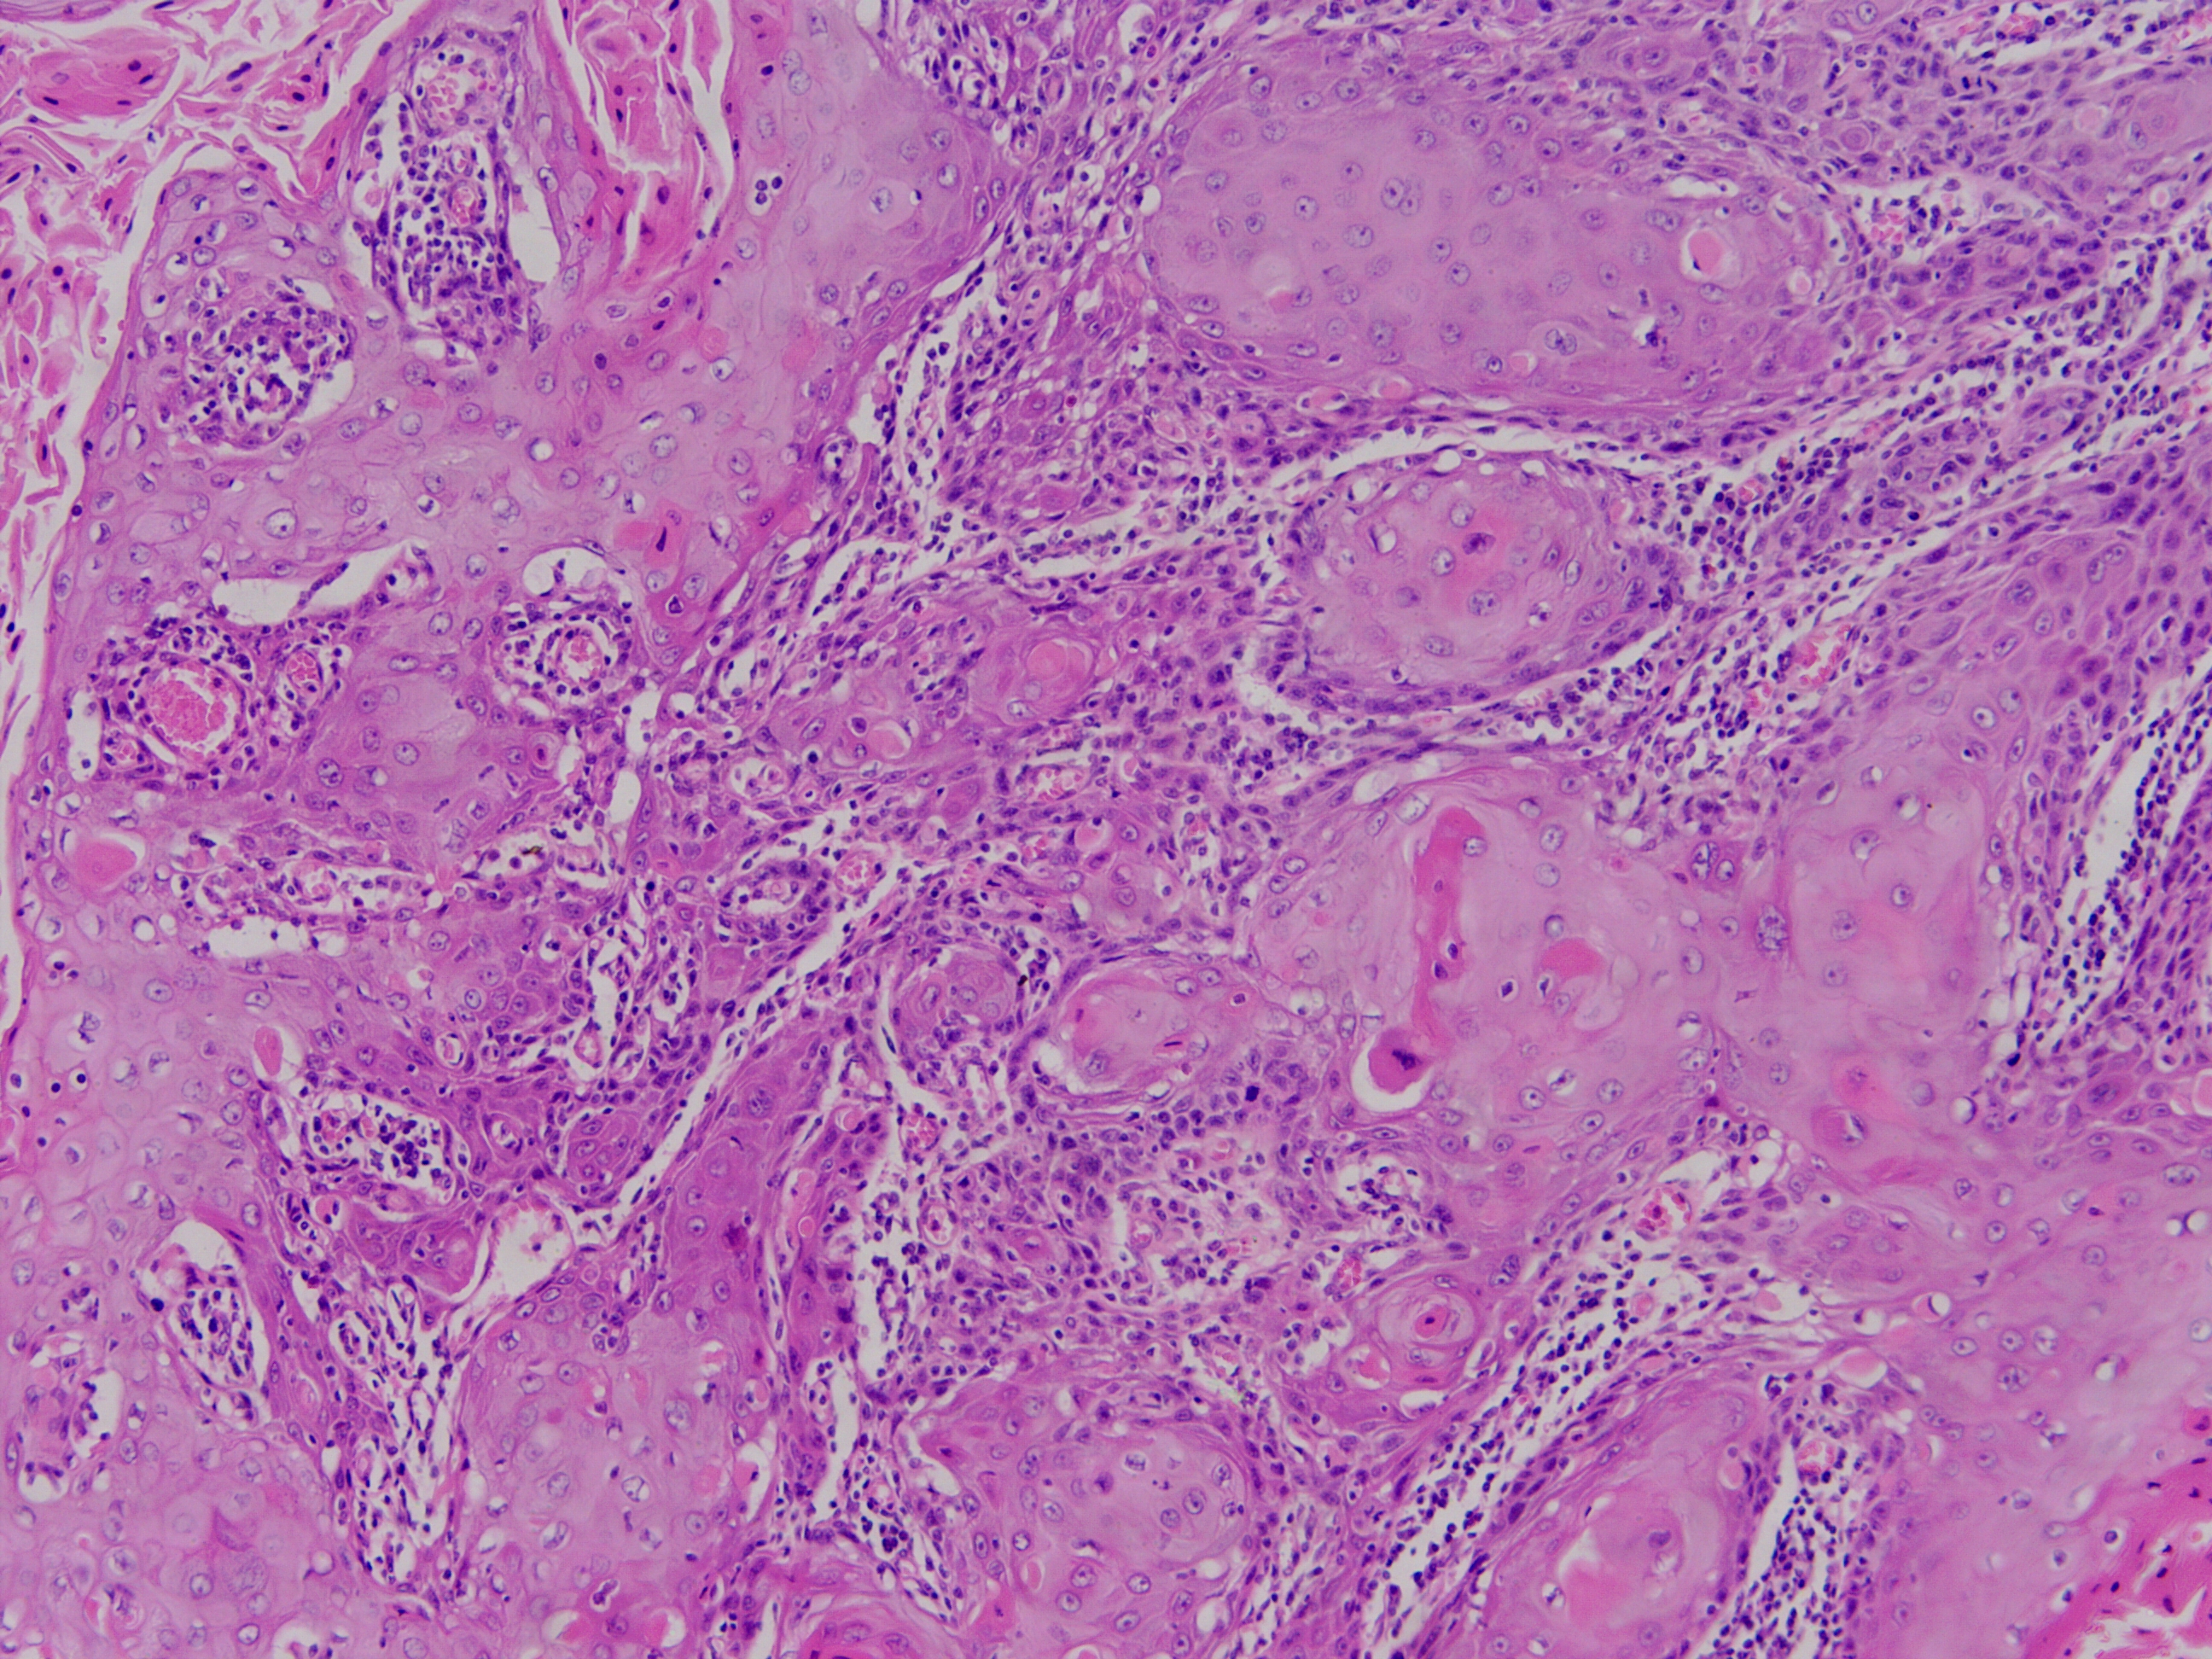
View 1: 10x objective.
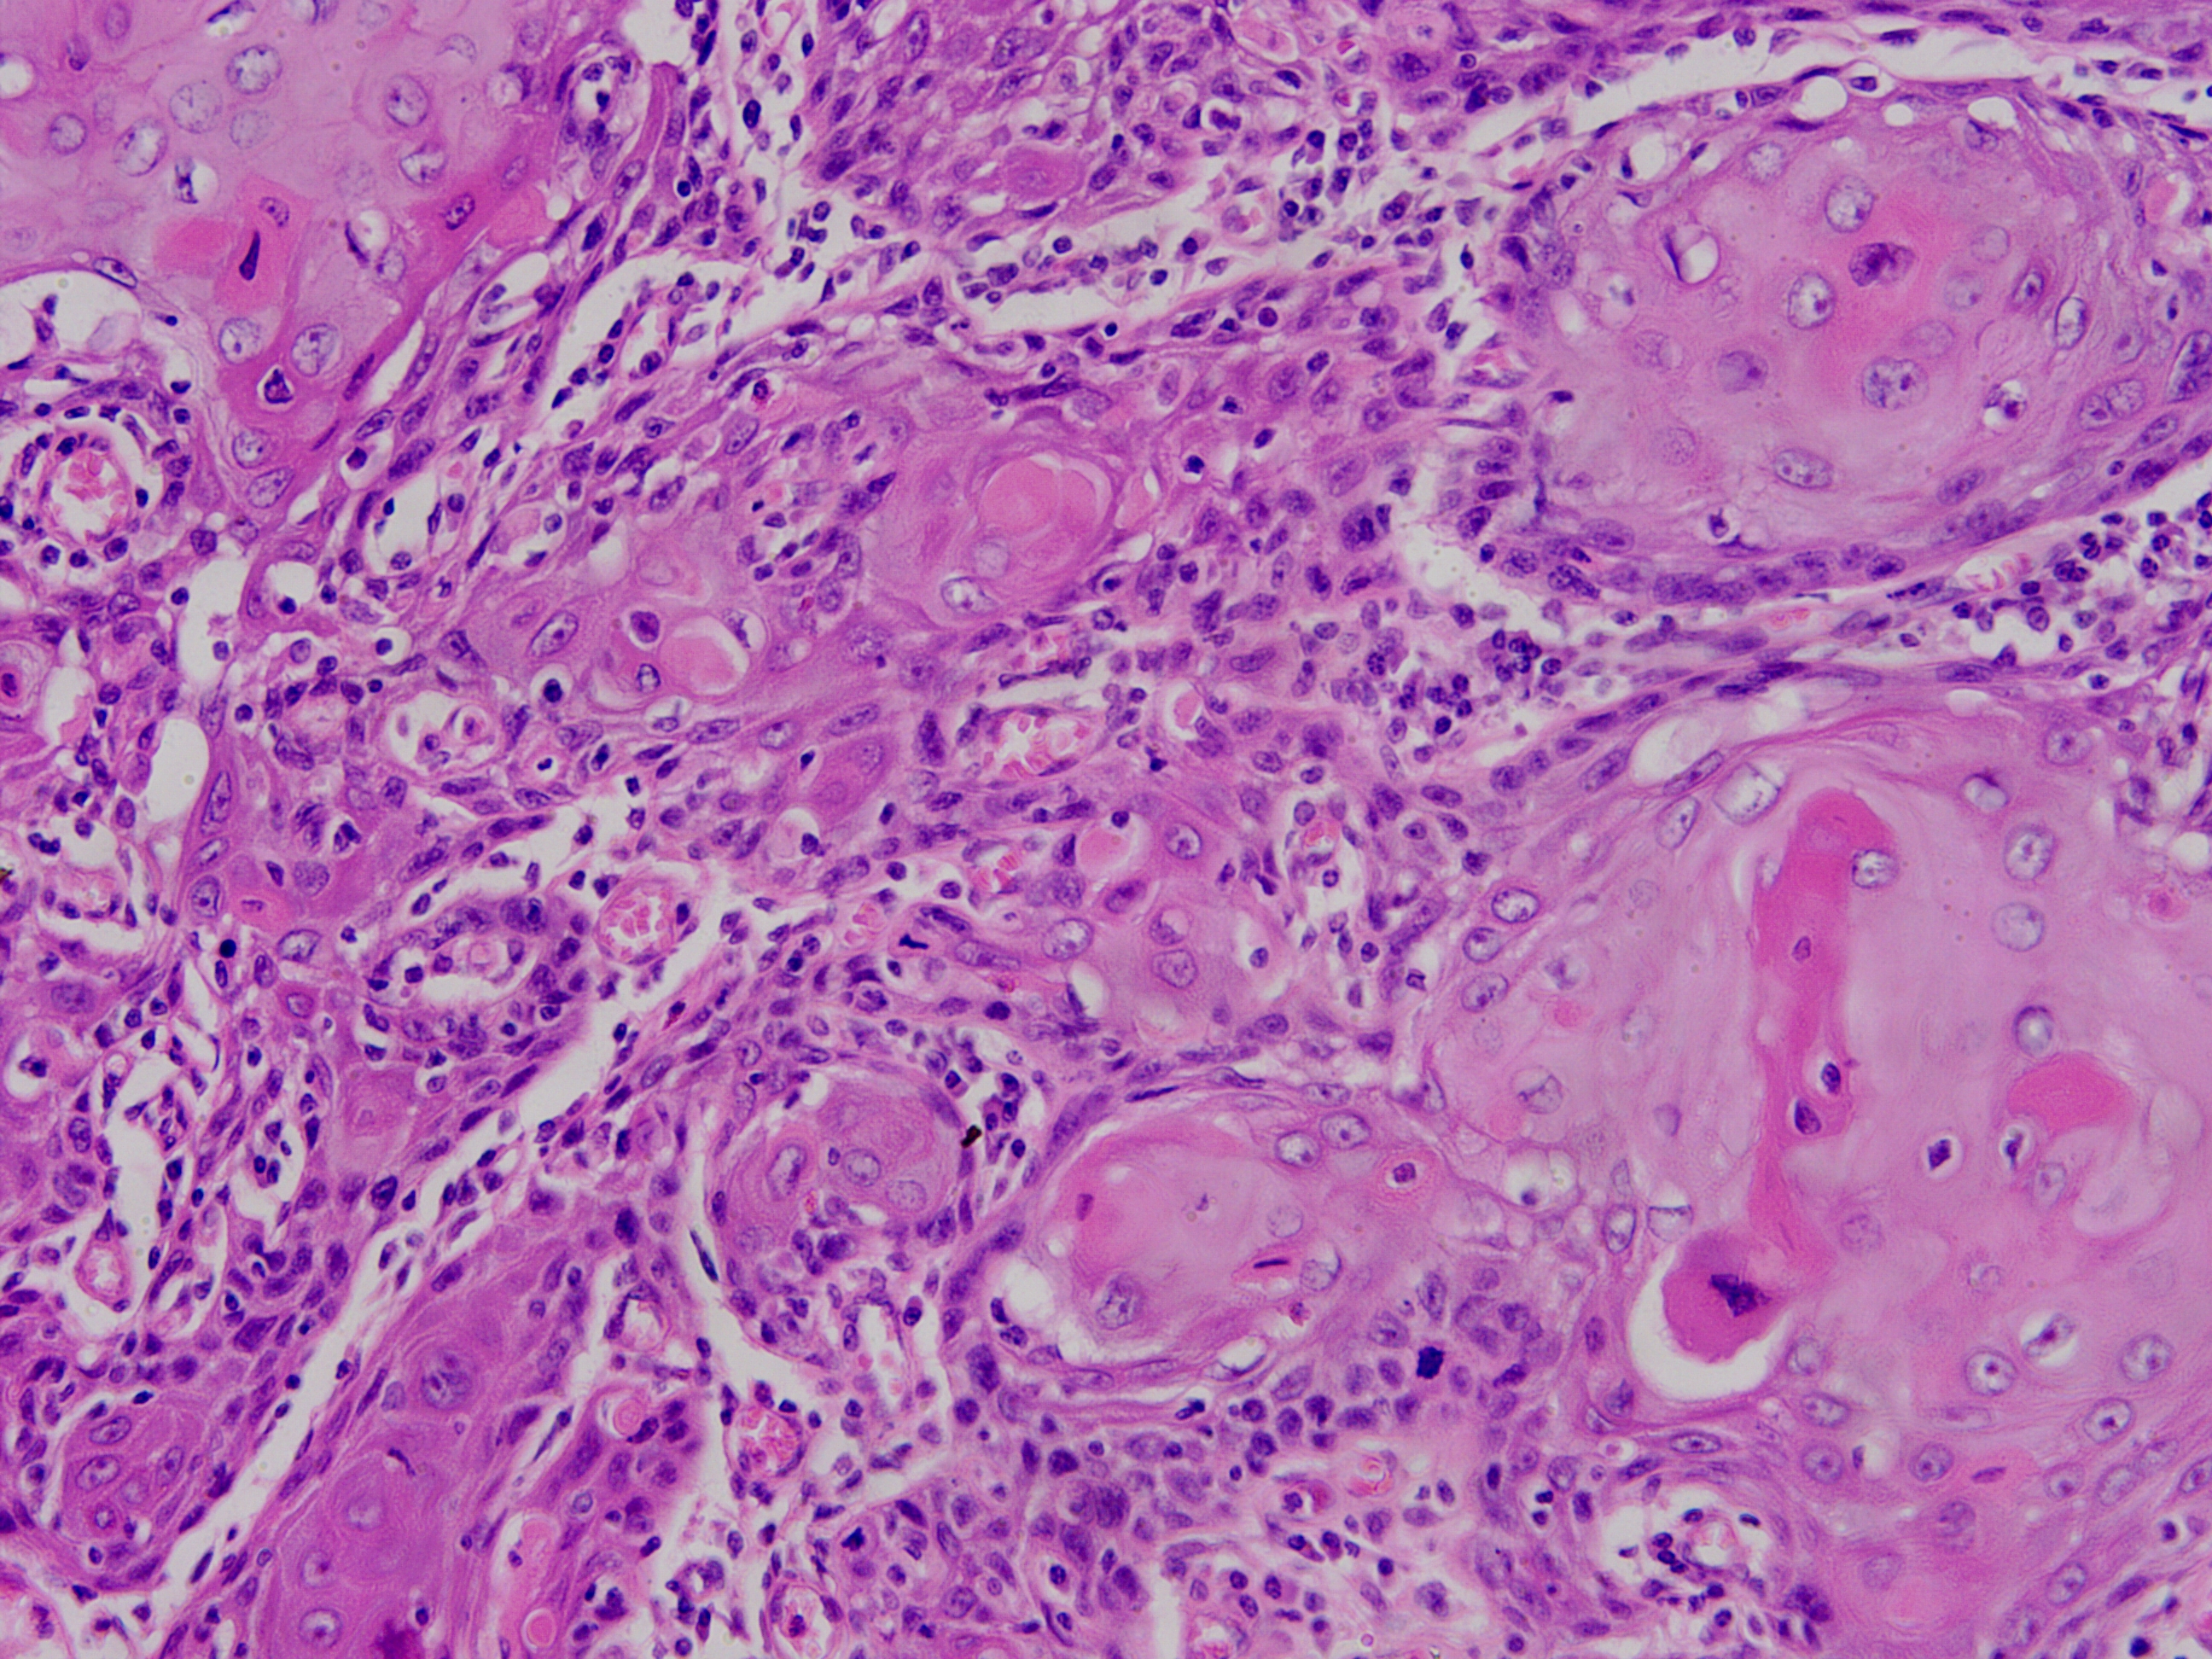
View 2: 20x objective.
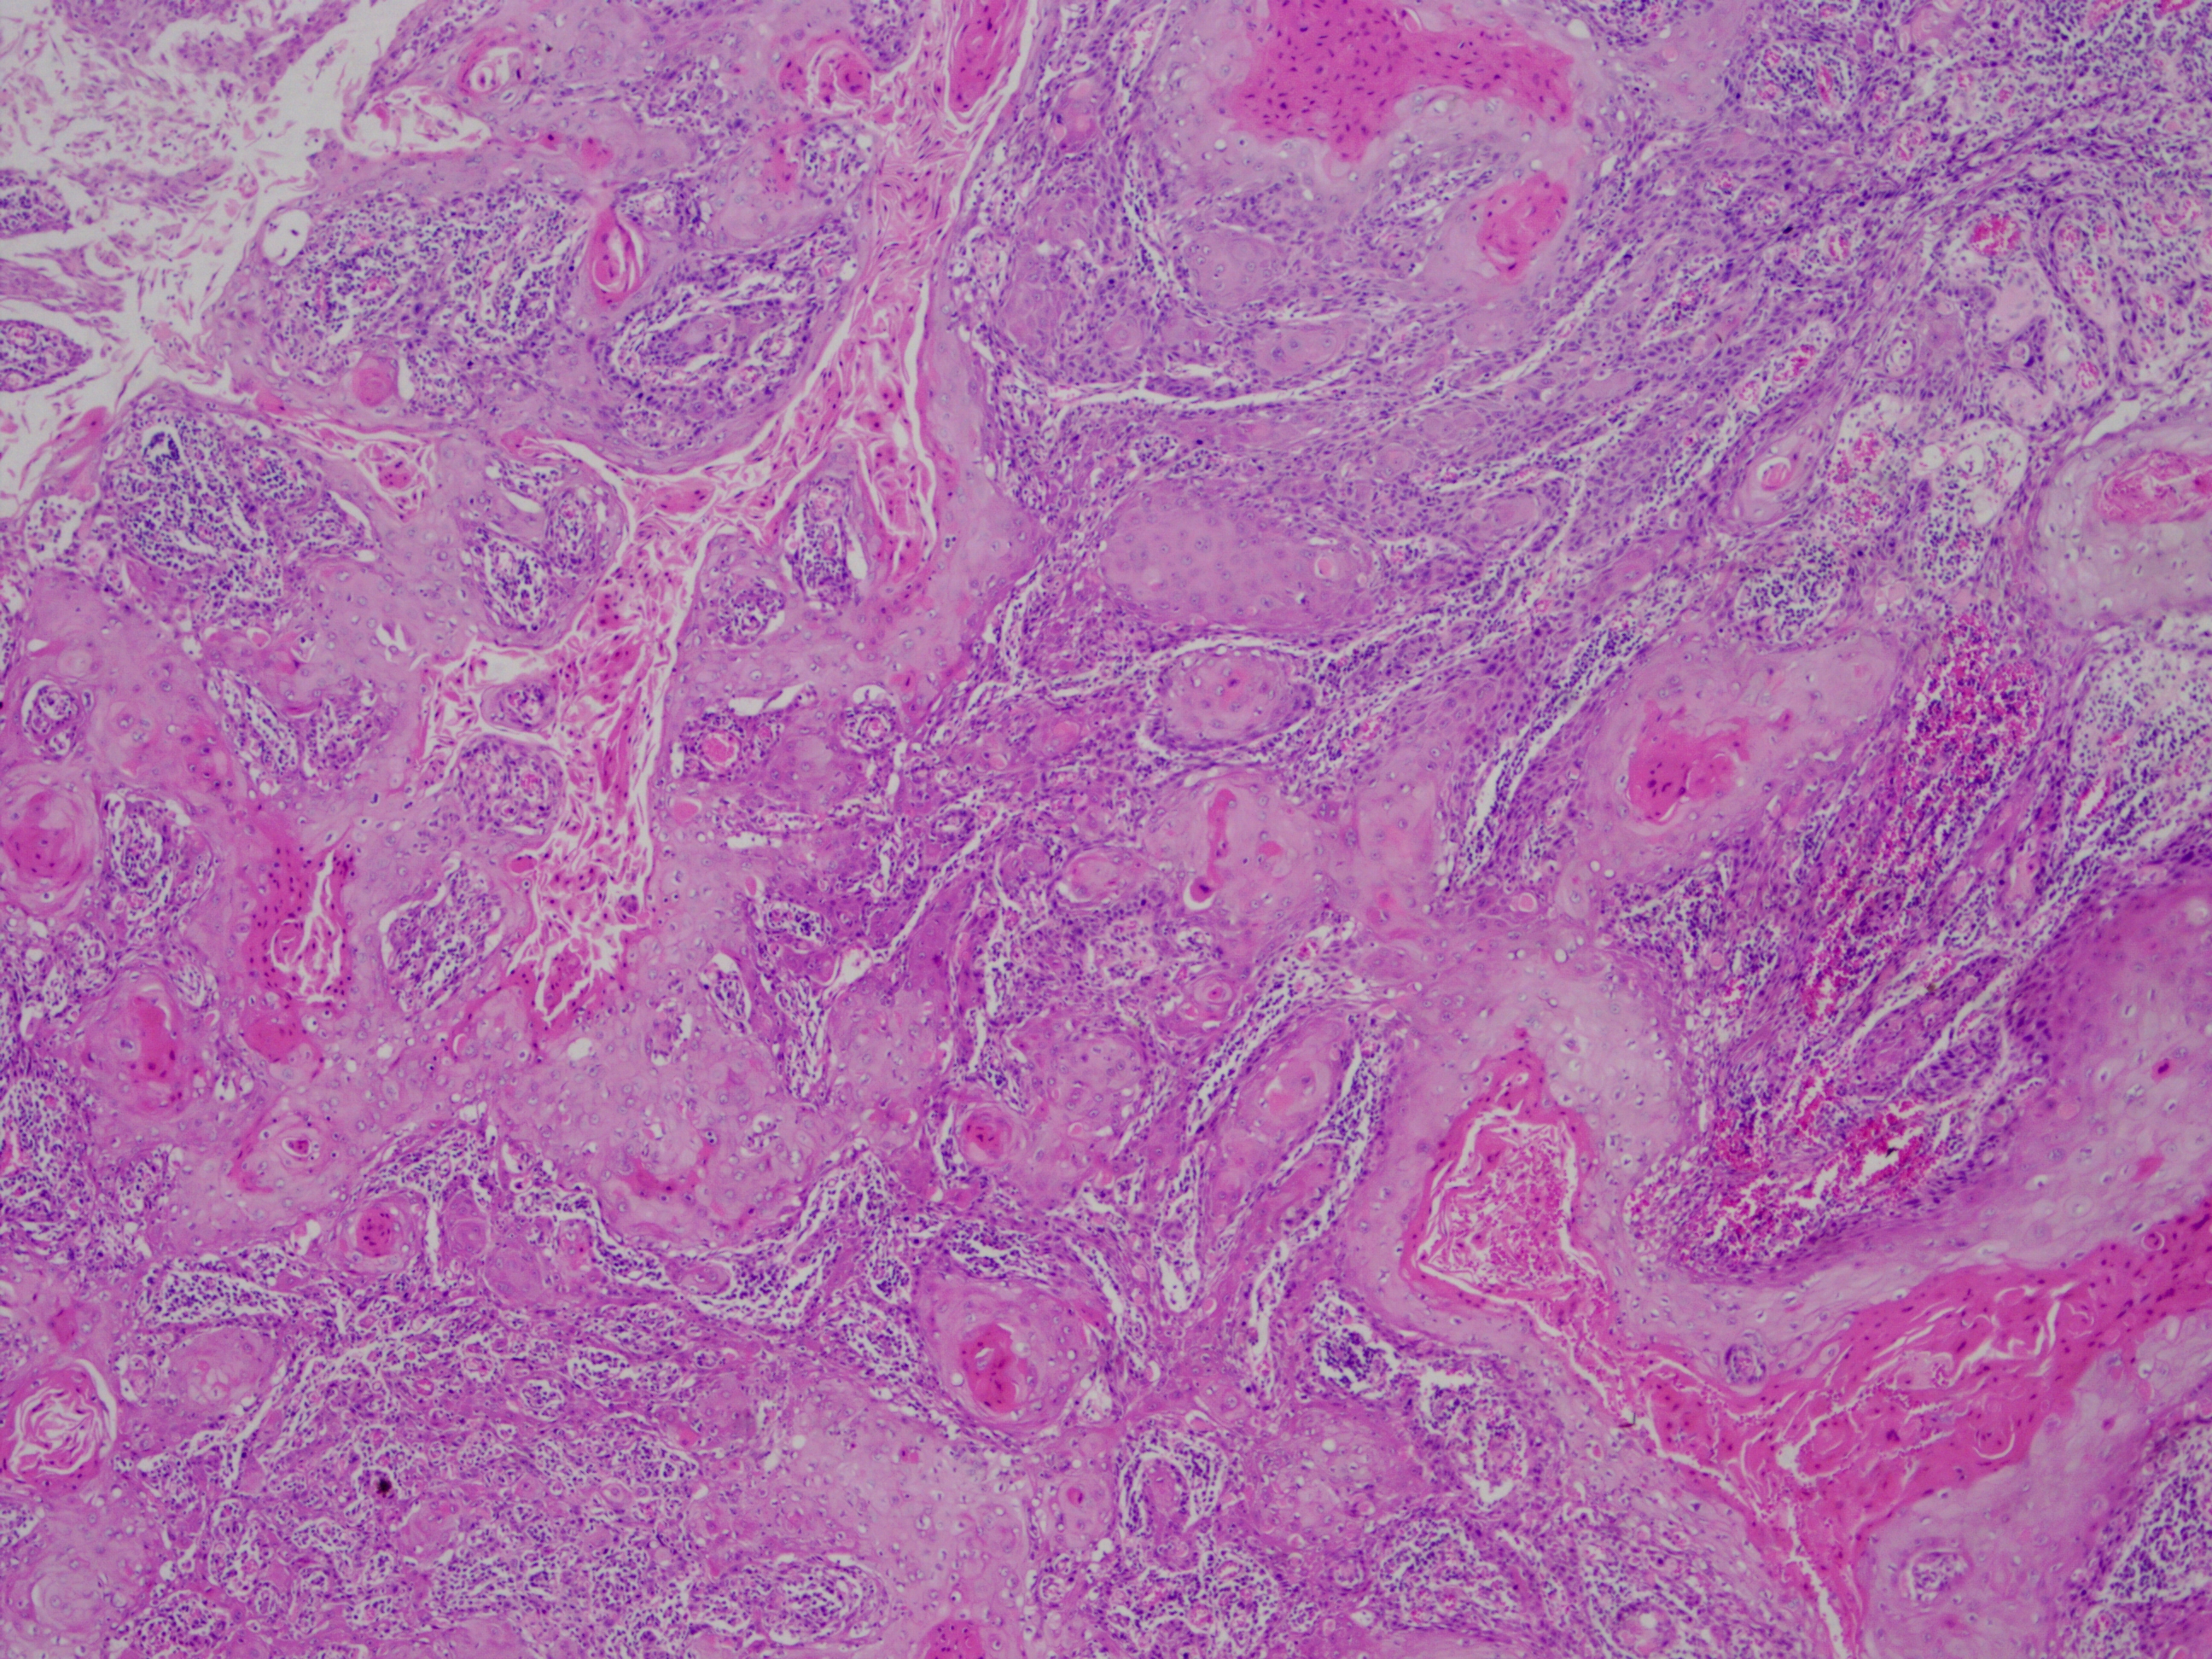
View 3: 4x objective.
Light microscopy, hematoxylin and eosin stain, tissue from the buccal mucosa. In view is the central part of the tumor.
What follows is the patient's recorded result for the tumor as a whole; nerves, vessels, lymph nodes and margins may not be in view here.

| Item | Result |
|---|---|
| Diagnosis | squamous cell carcinoma |
| Differentiation | moderately differentiated |
| Intravascular tumor emboli | none recorded |
| Perineural invasion (PNI) | none recorded |
| Lymph node metastasis | none recorded |
| Resection margin | negative |